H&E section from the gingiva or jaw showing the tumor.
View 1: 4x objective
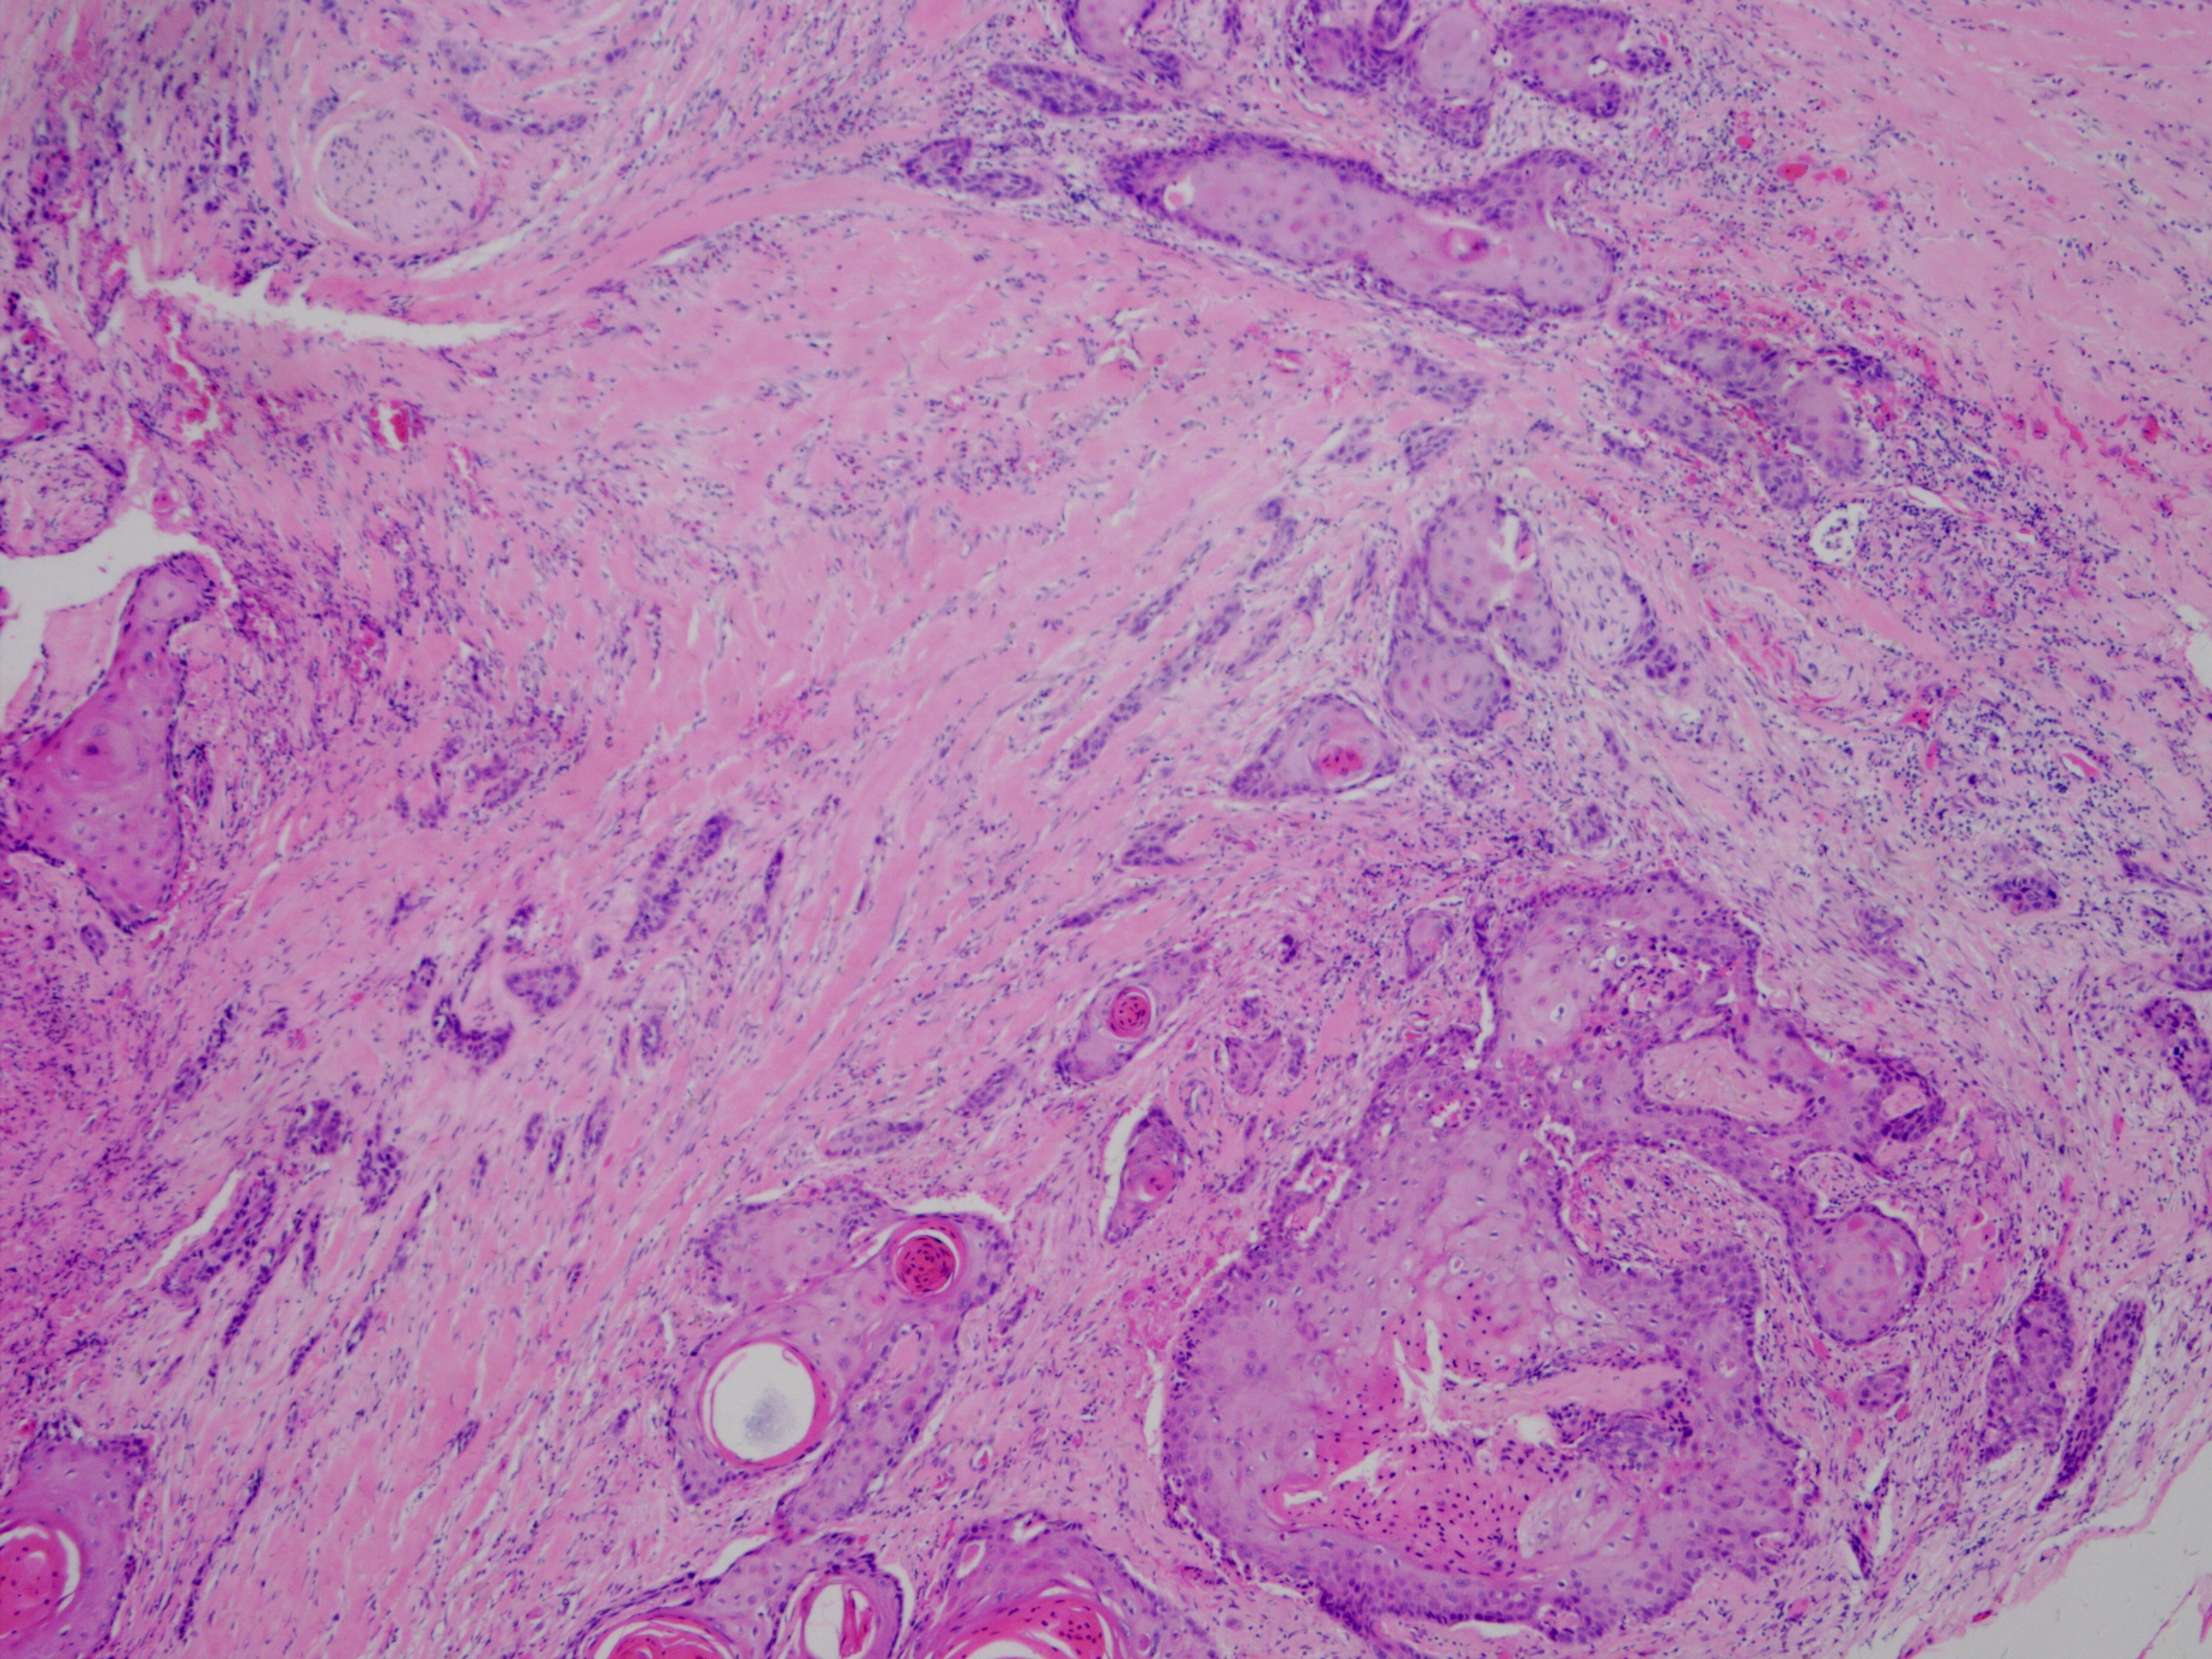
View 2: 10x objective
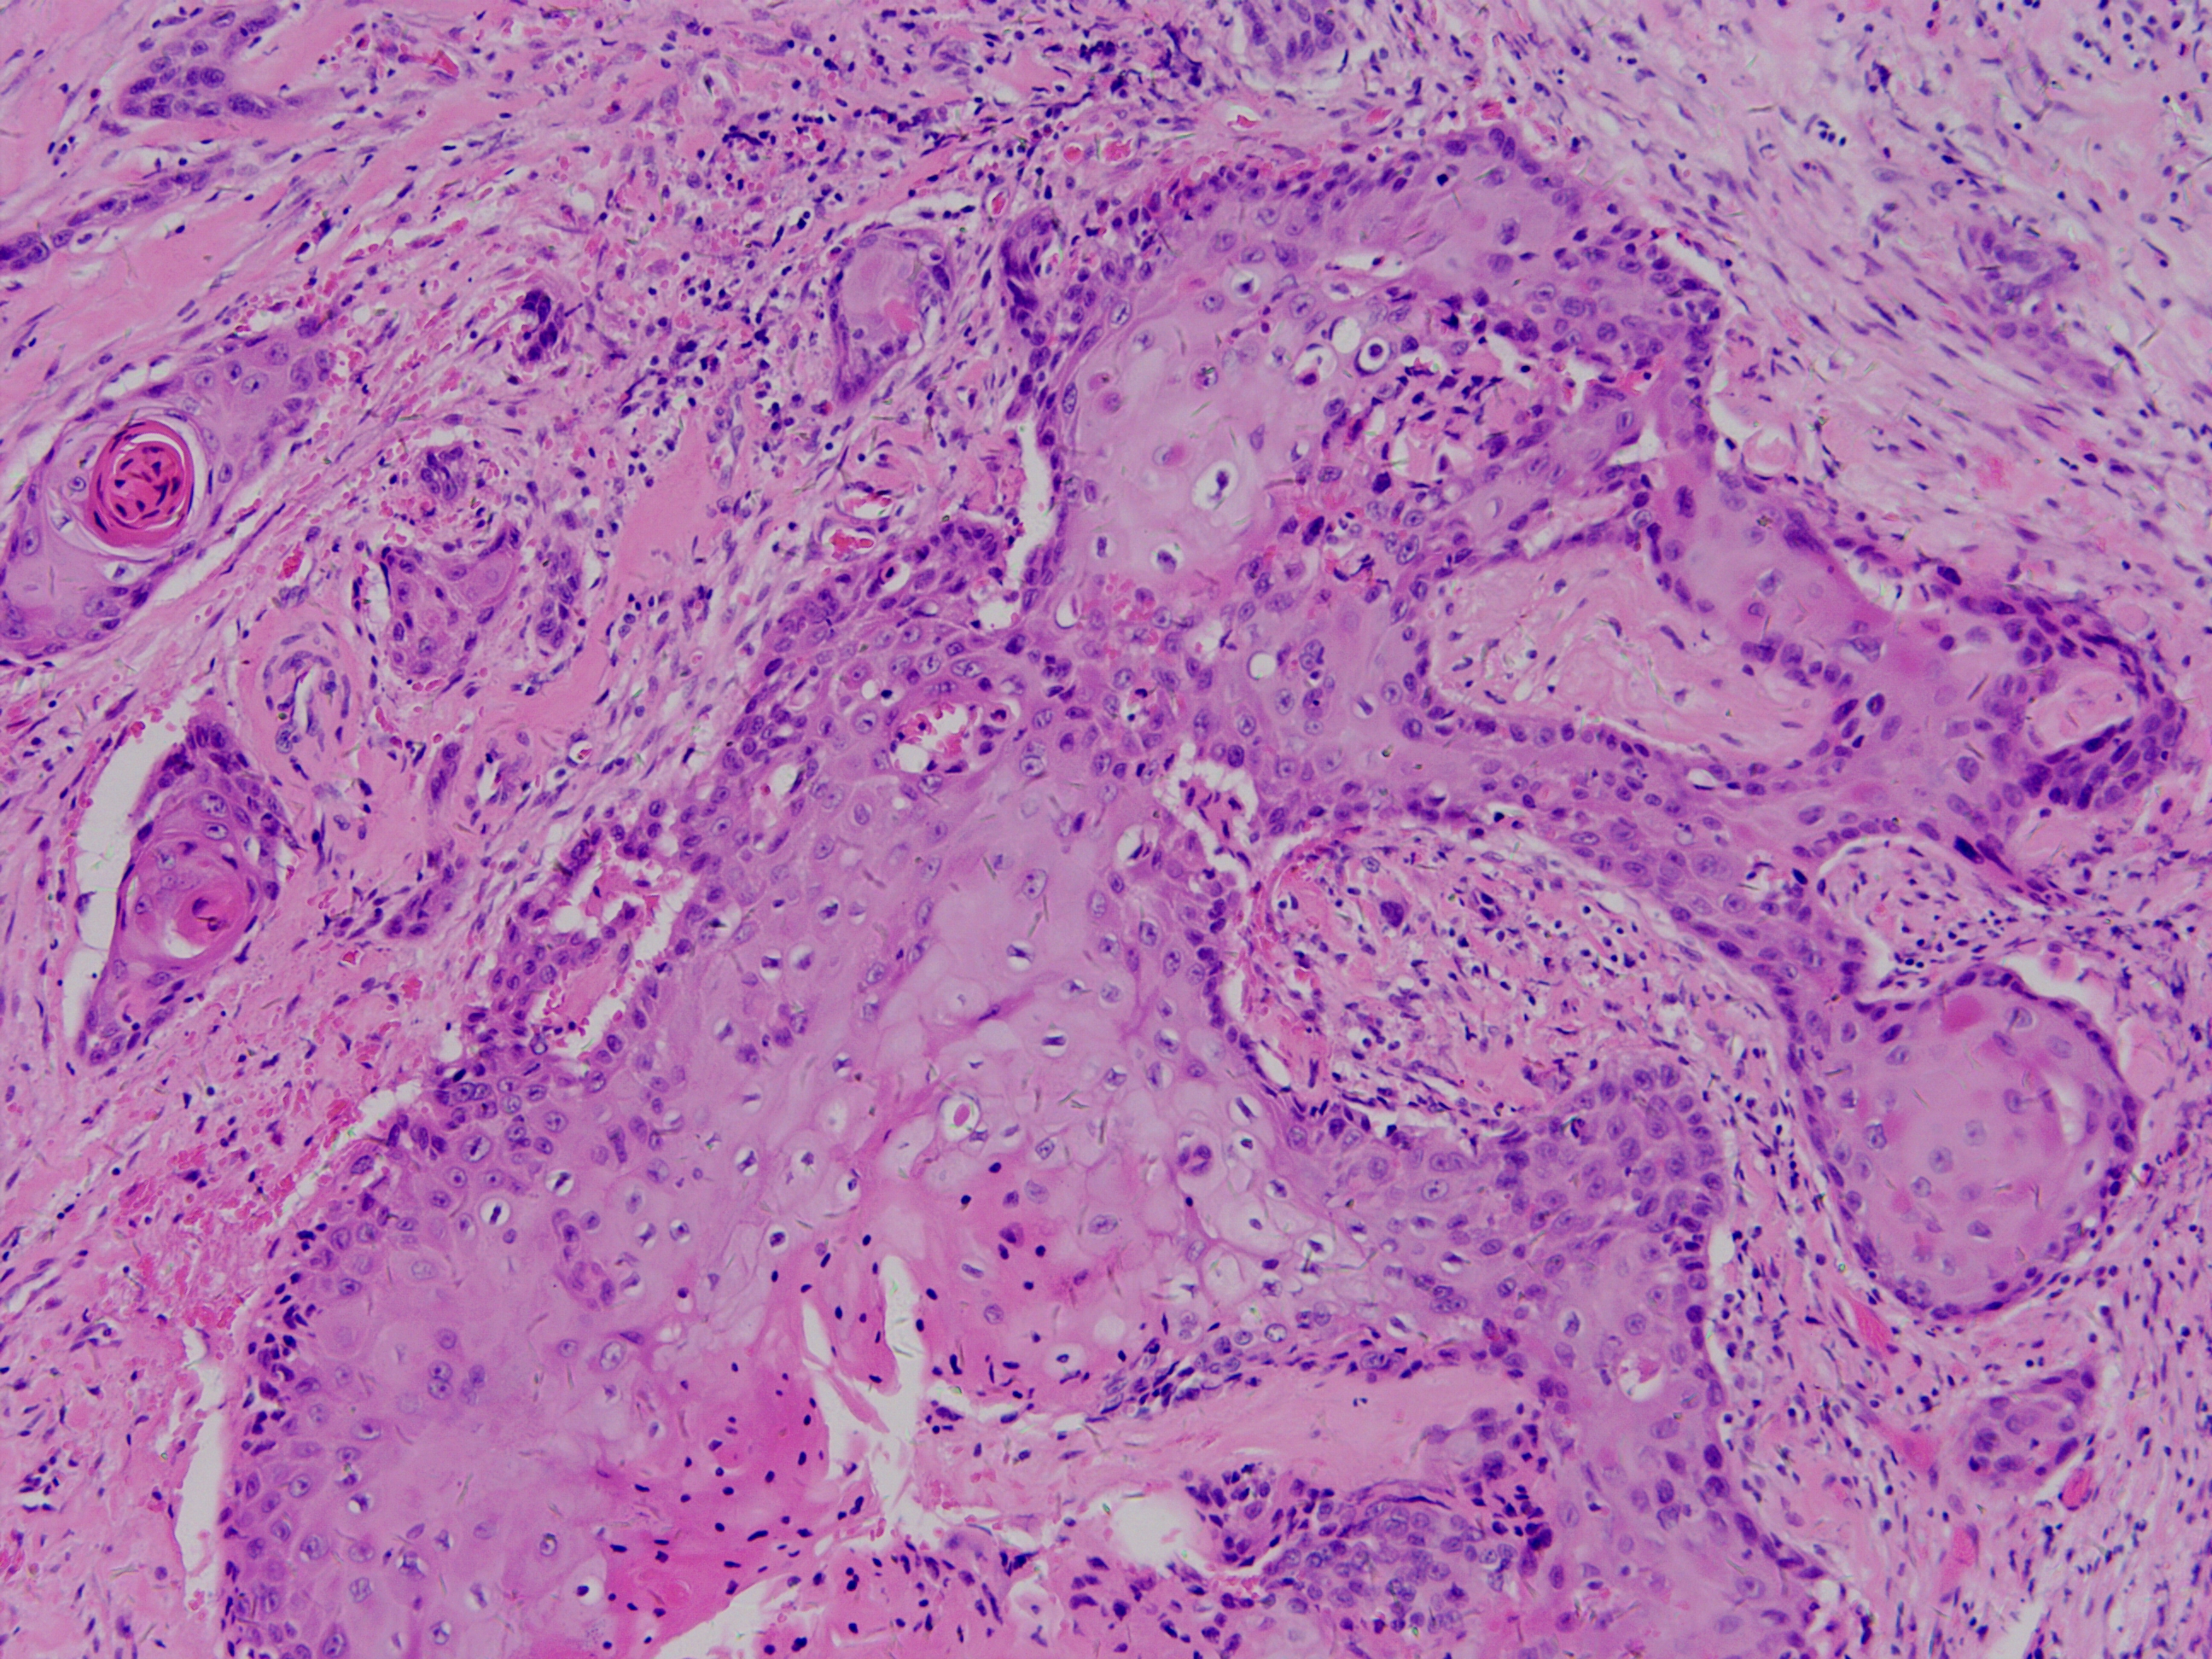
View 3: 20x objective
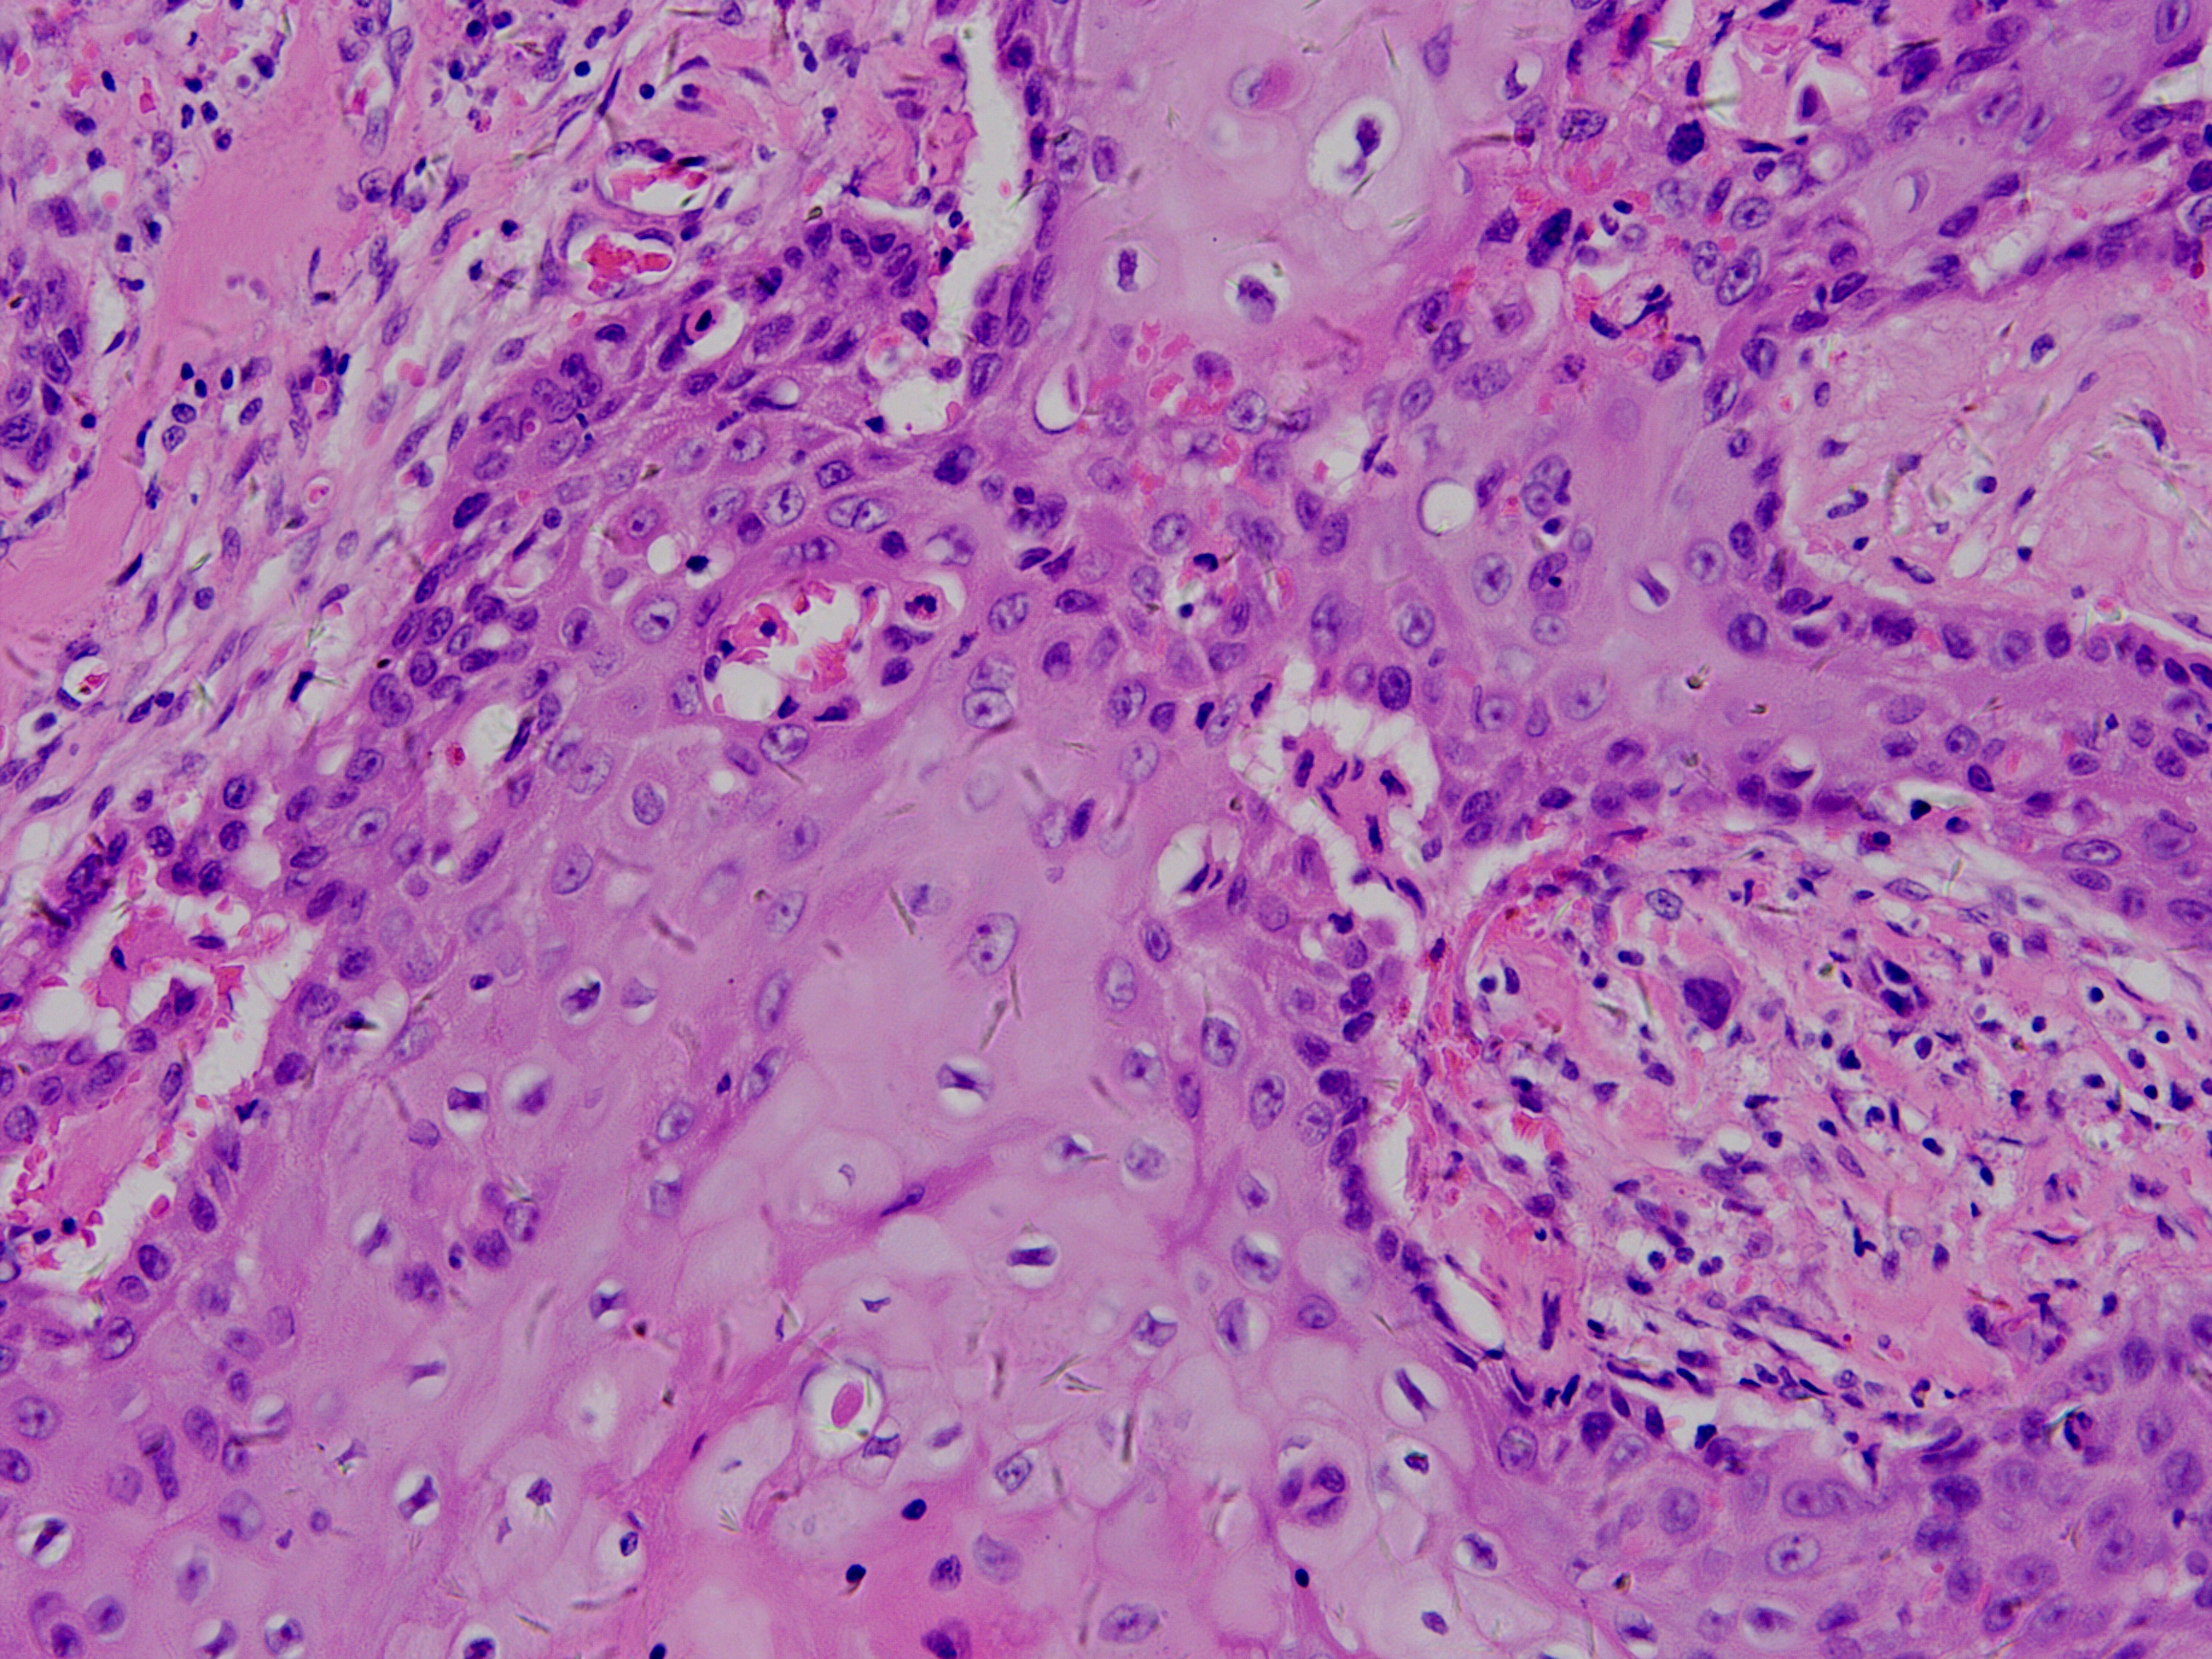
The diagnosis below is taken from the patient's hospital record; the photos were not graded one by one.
Pathology gave a diagnosis of well differentiated oral squamous cell carcinoma.